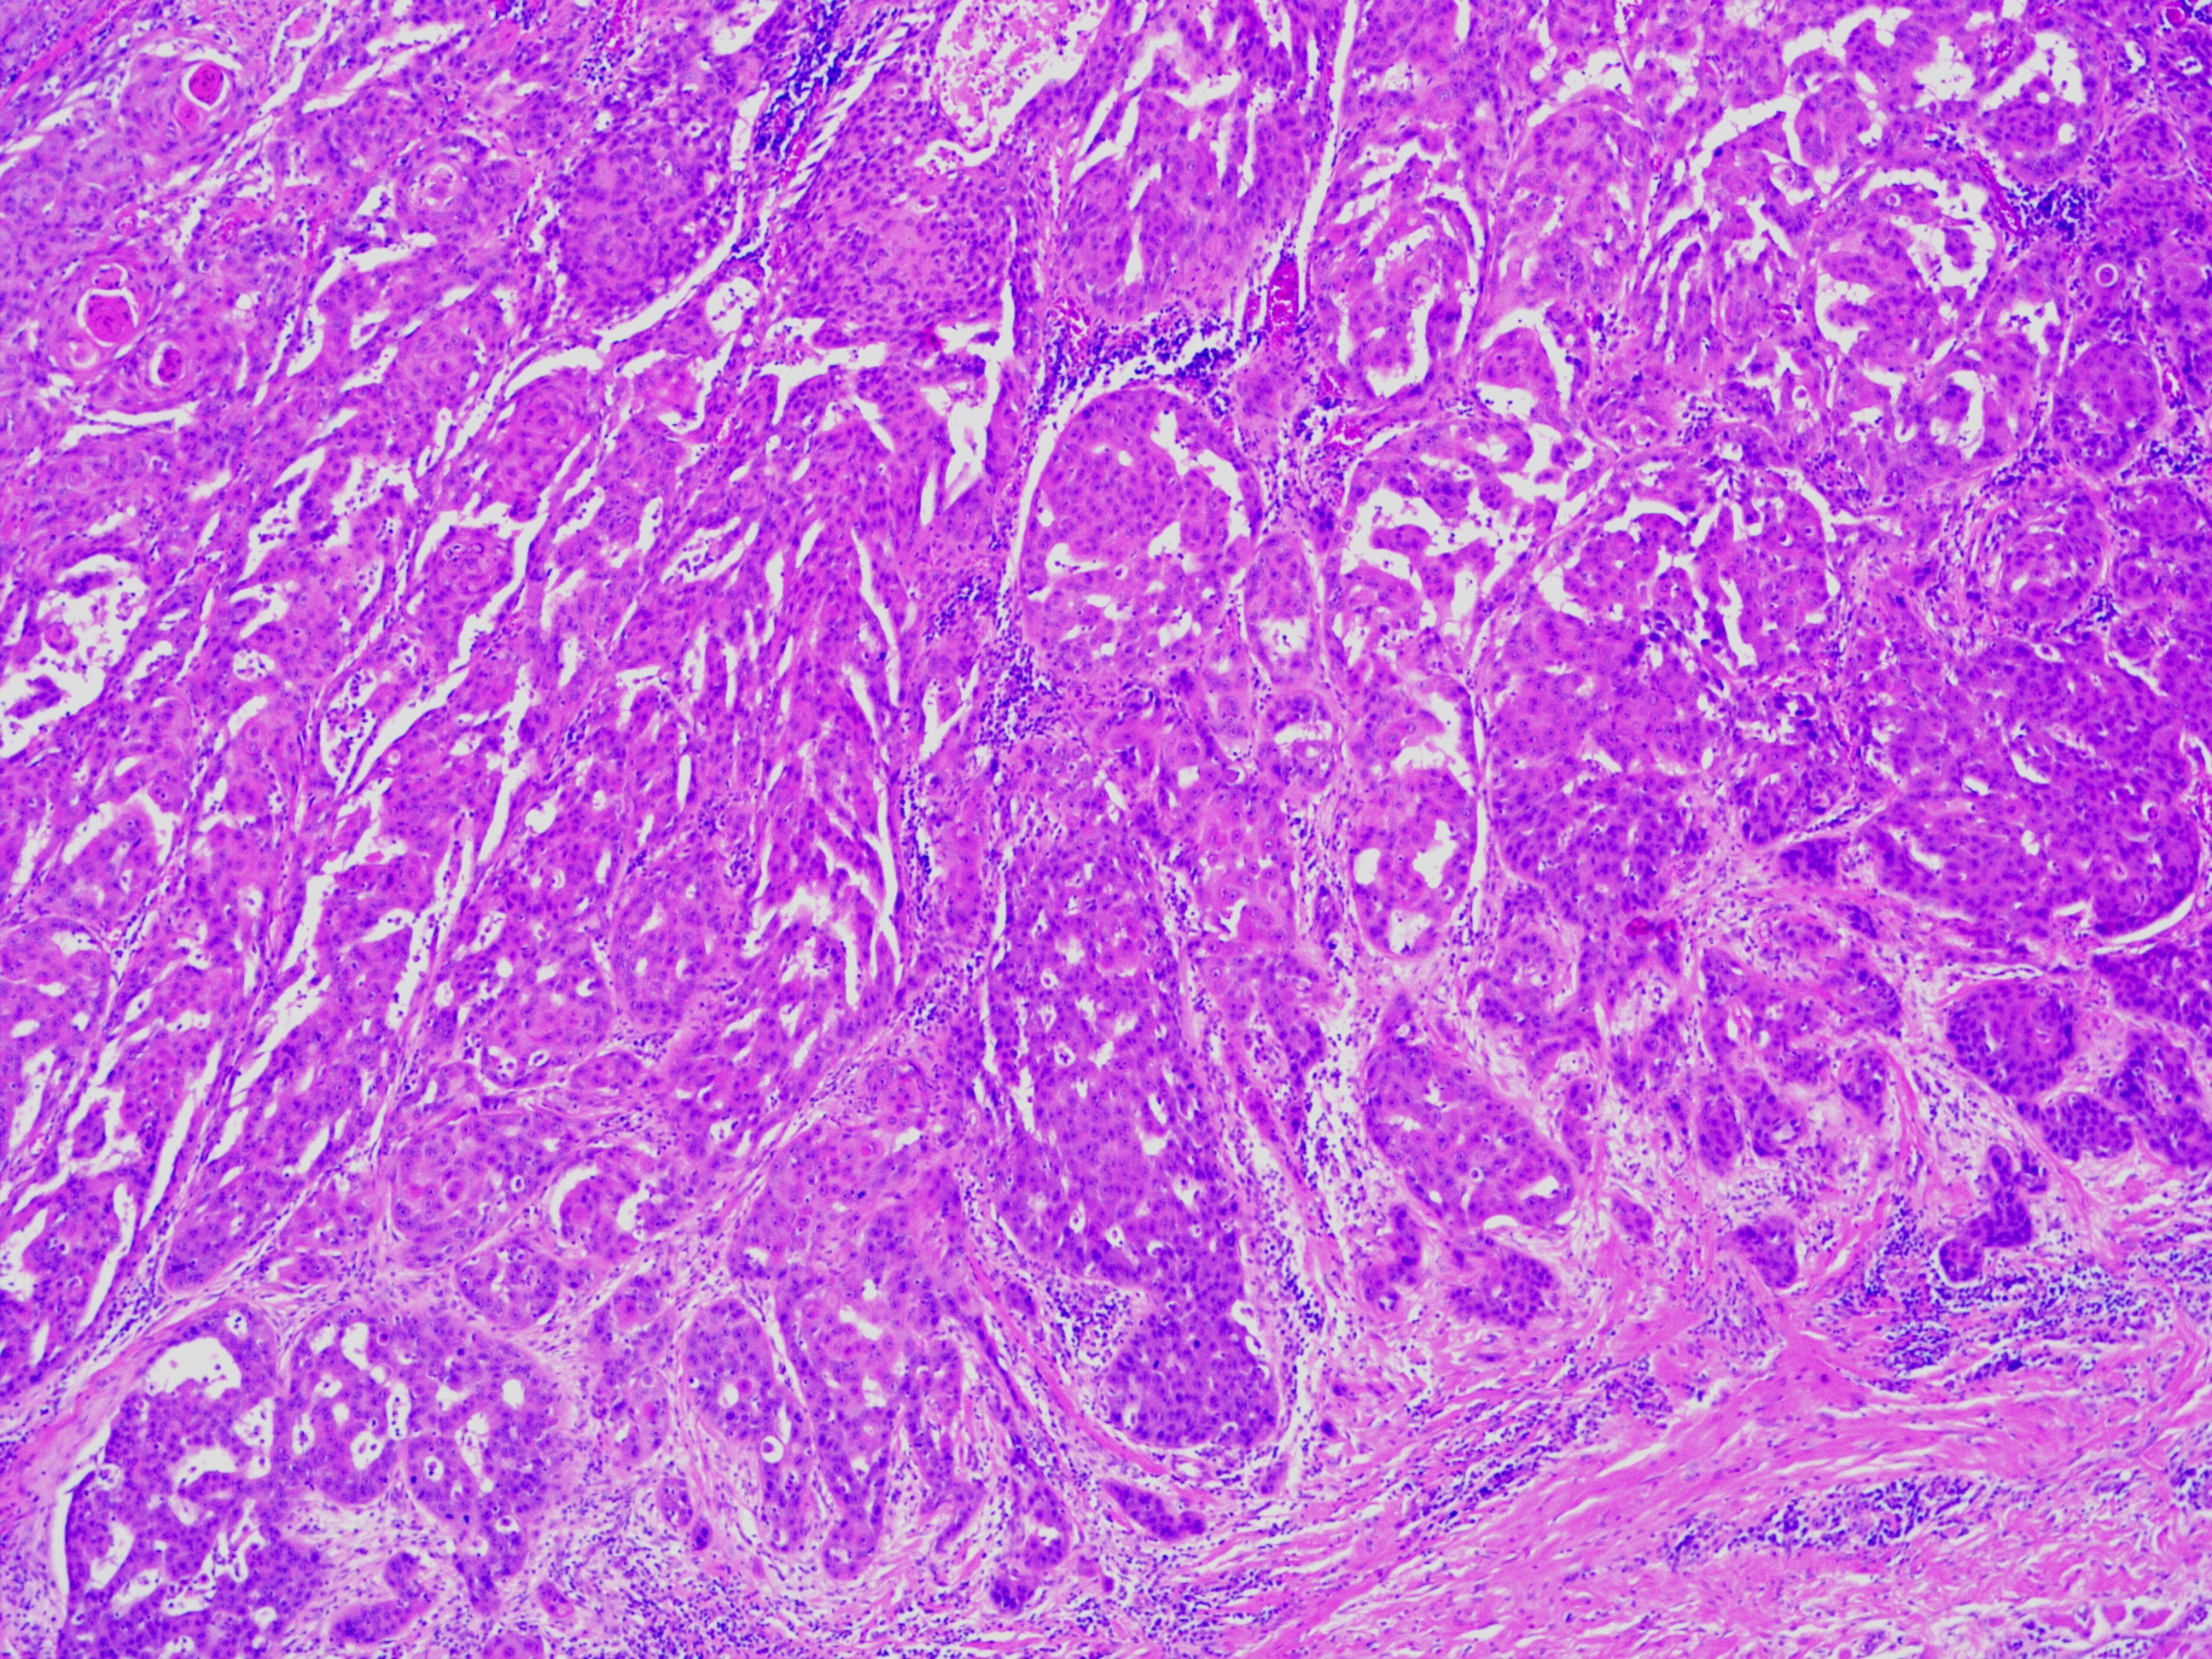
Figure 1. H&E, 4× objective.
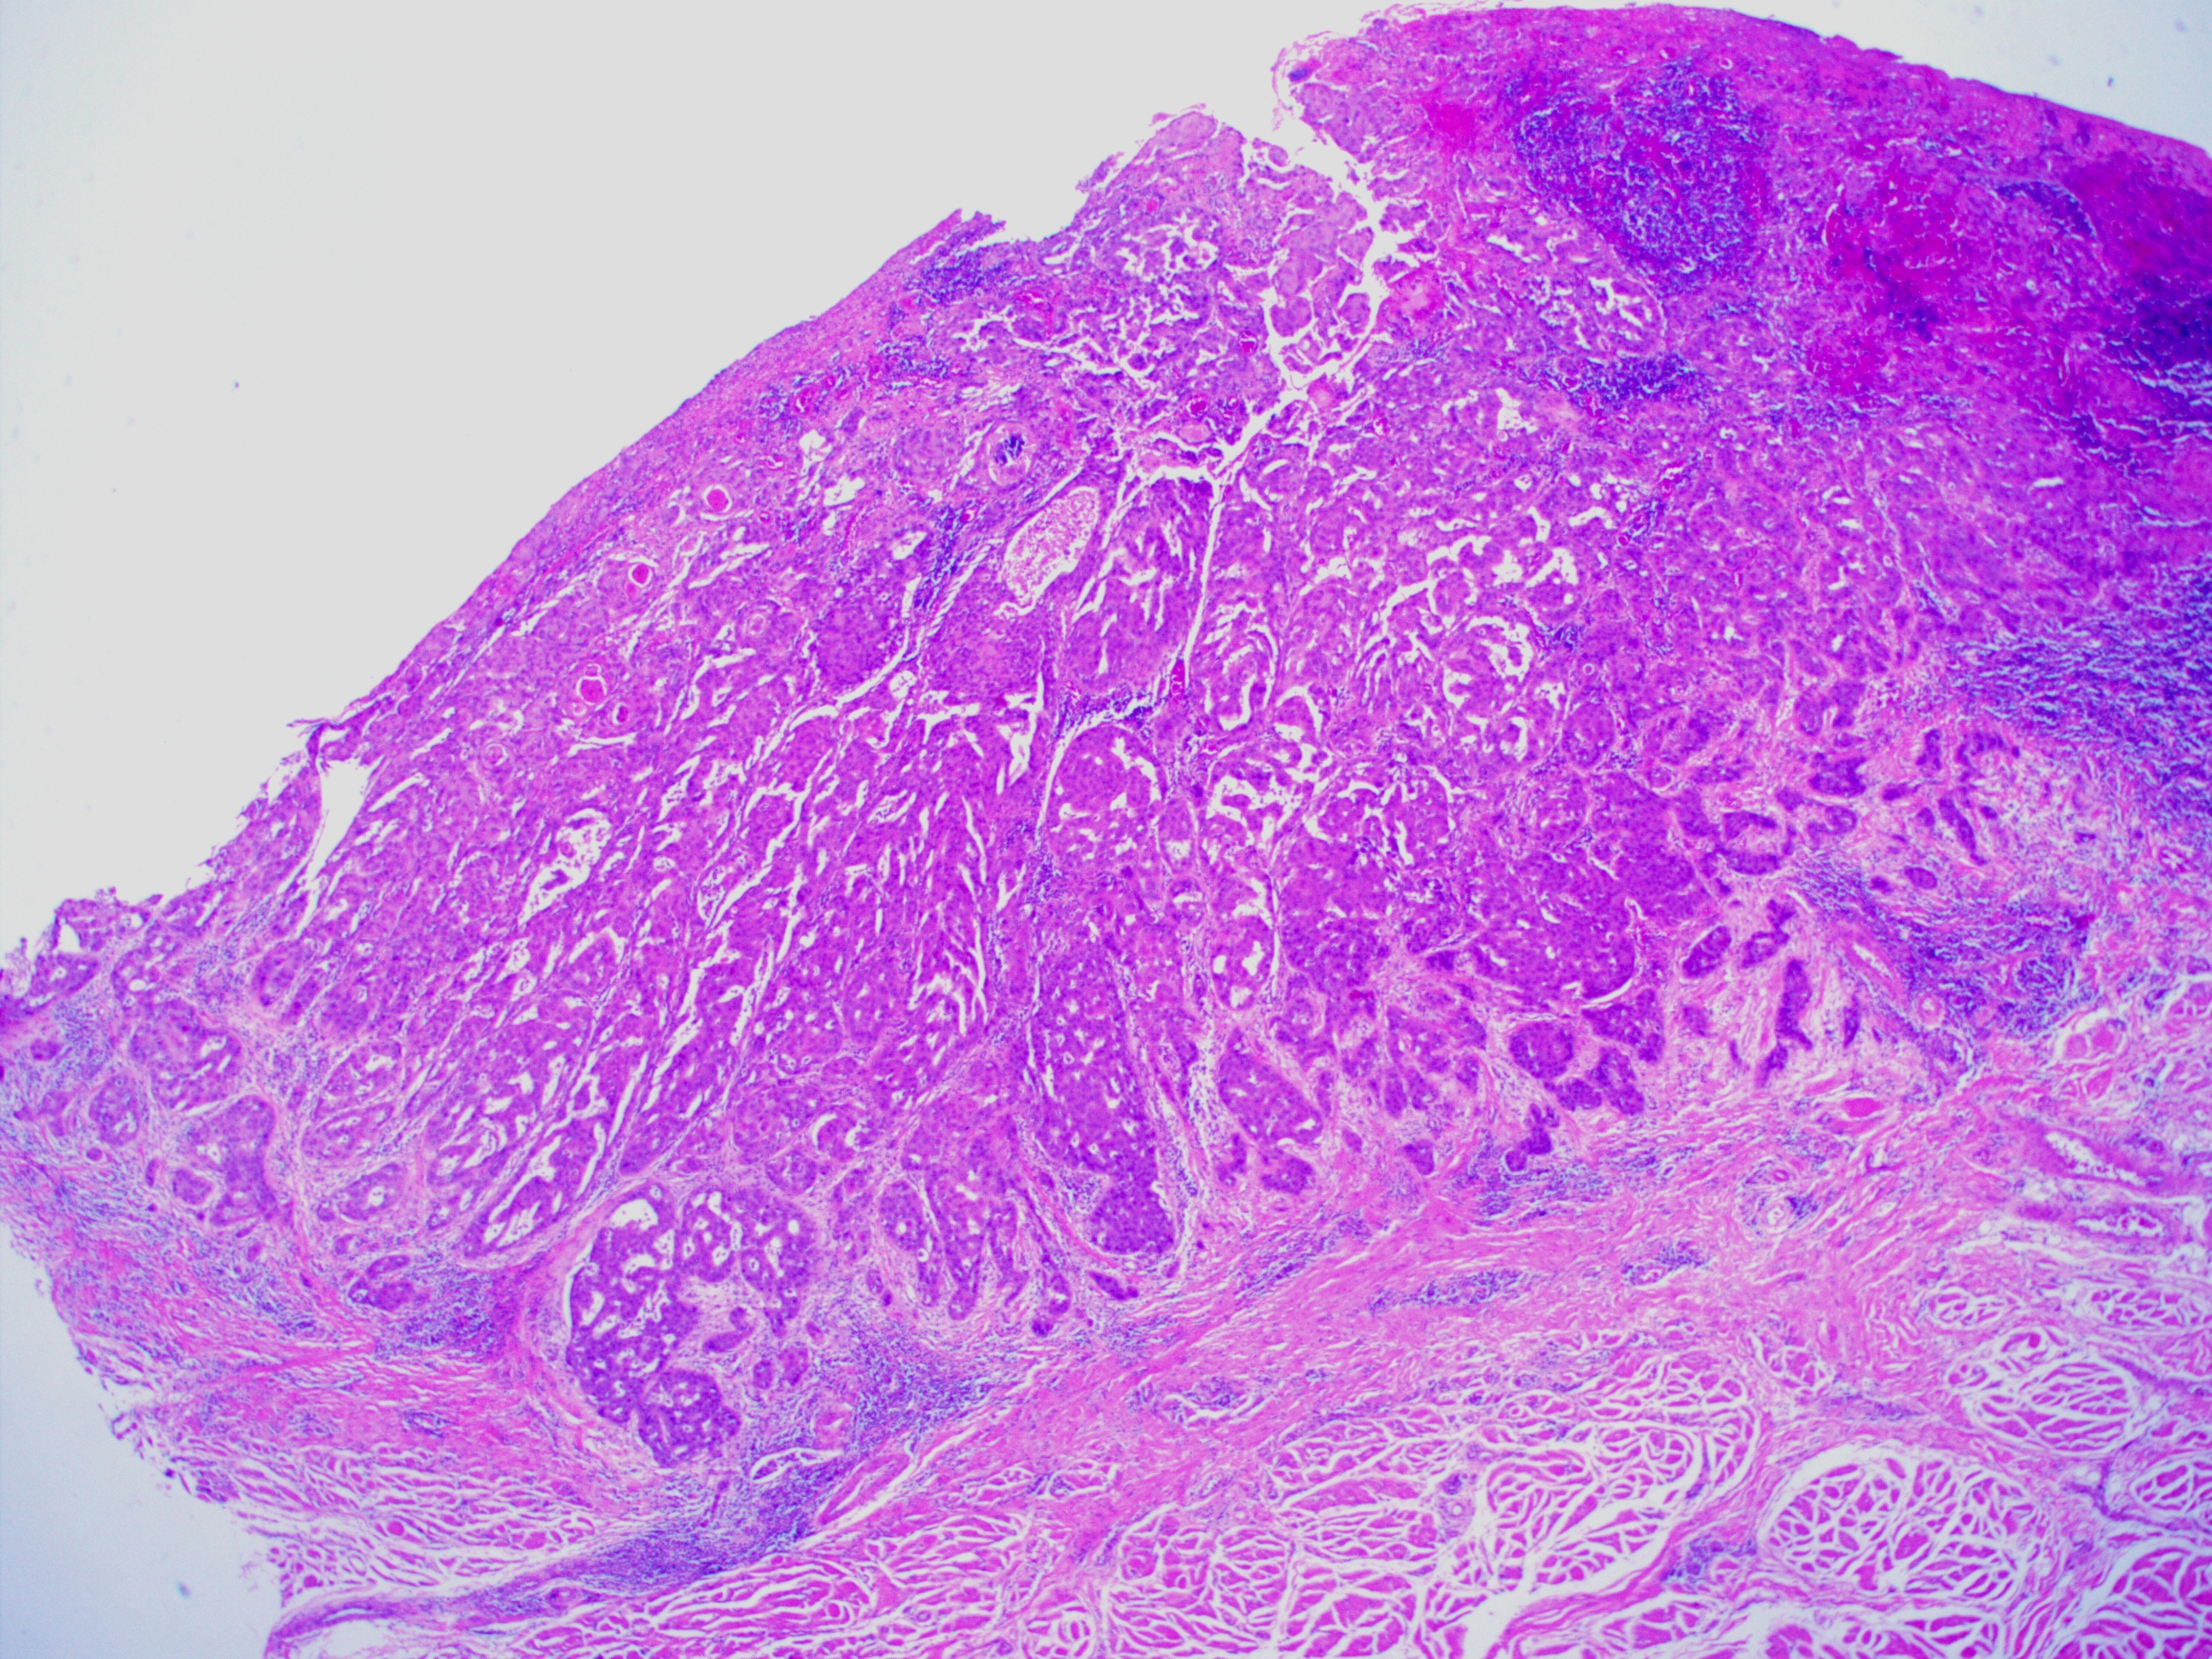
Figure 2. H&E, 2× objective.
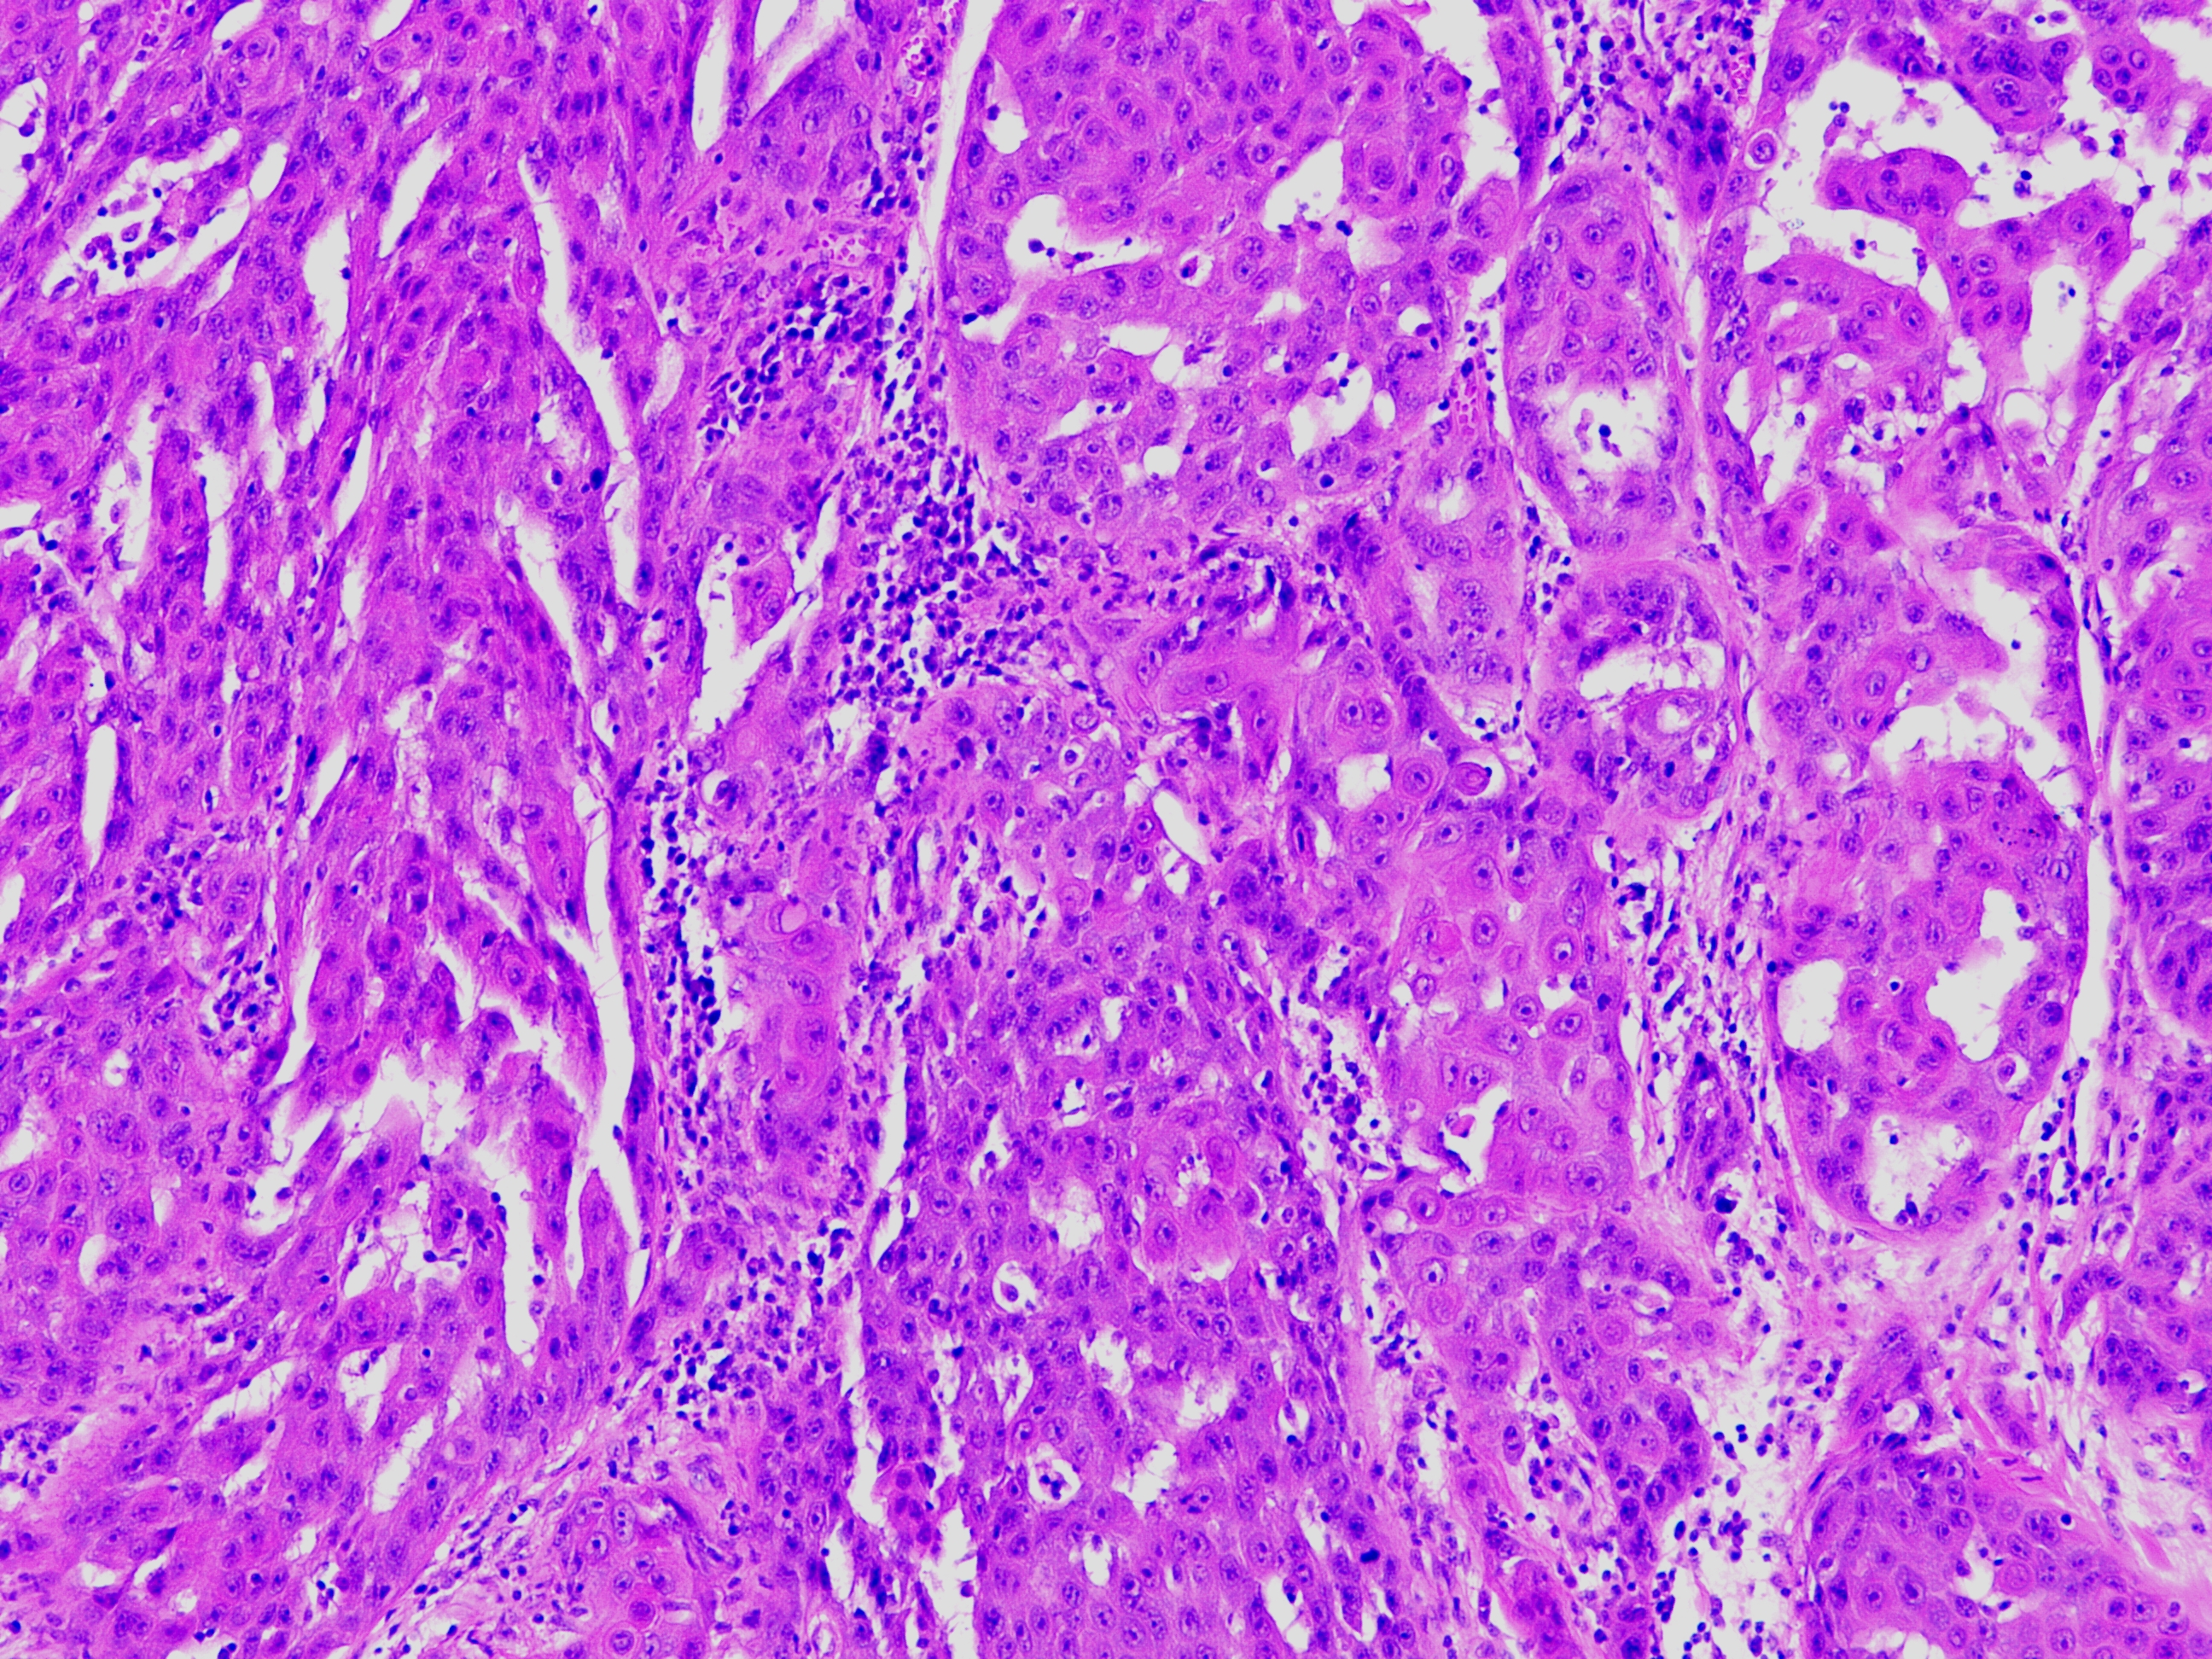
Figure 3. H&E, 10× objective.
Three microscope photos: a lesion removed from the gingiva or jaw, stained with H&E, showing the central part of the tumor.
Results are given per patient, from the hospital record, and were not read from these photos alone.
Diagnosis: squamous cell carcinoma
Tumor differentiation: poorly differentiated
Perineural invasion: none recorded
Vascular invasion: none recorded
Metastasis to head and neck lymph nodes: yes
Surgical margin: clear of tumor